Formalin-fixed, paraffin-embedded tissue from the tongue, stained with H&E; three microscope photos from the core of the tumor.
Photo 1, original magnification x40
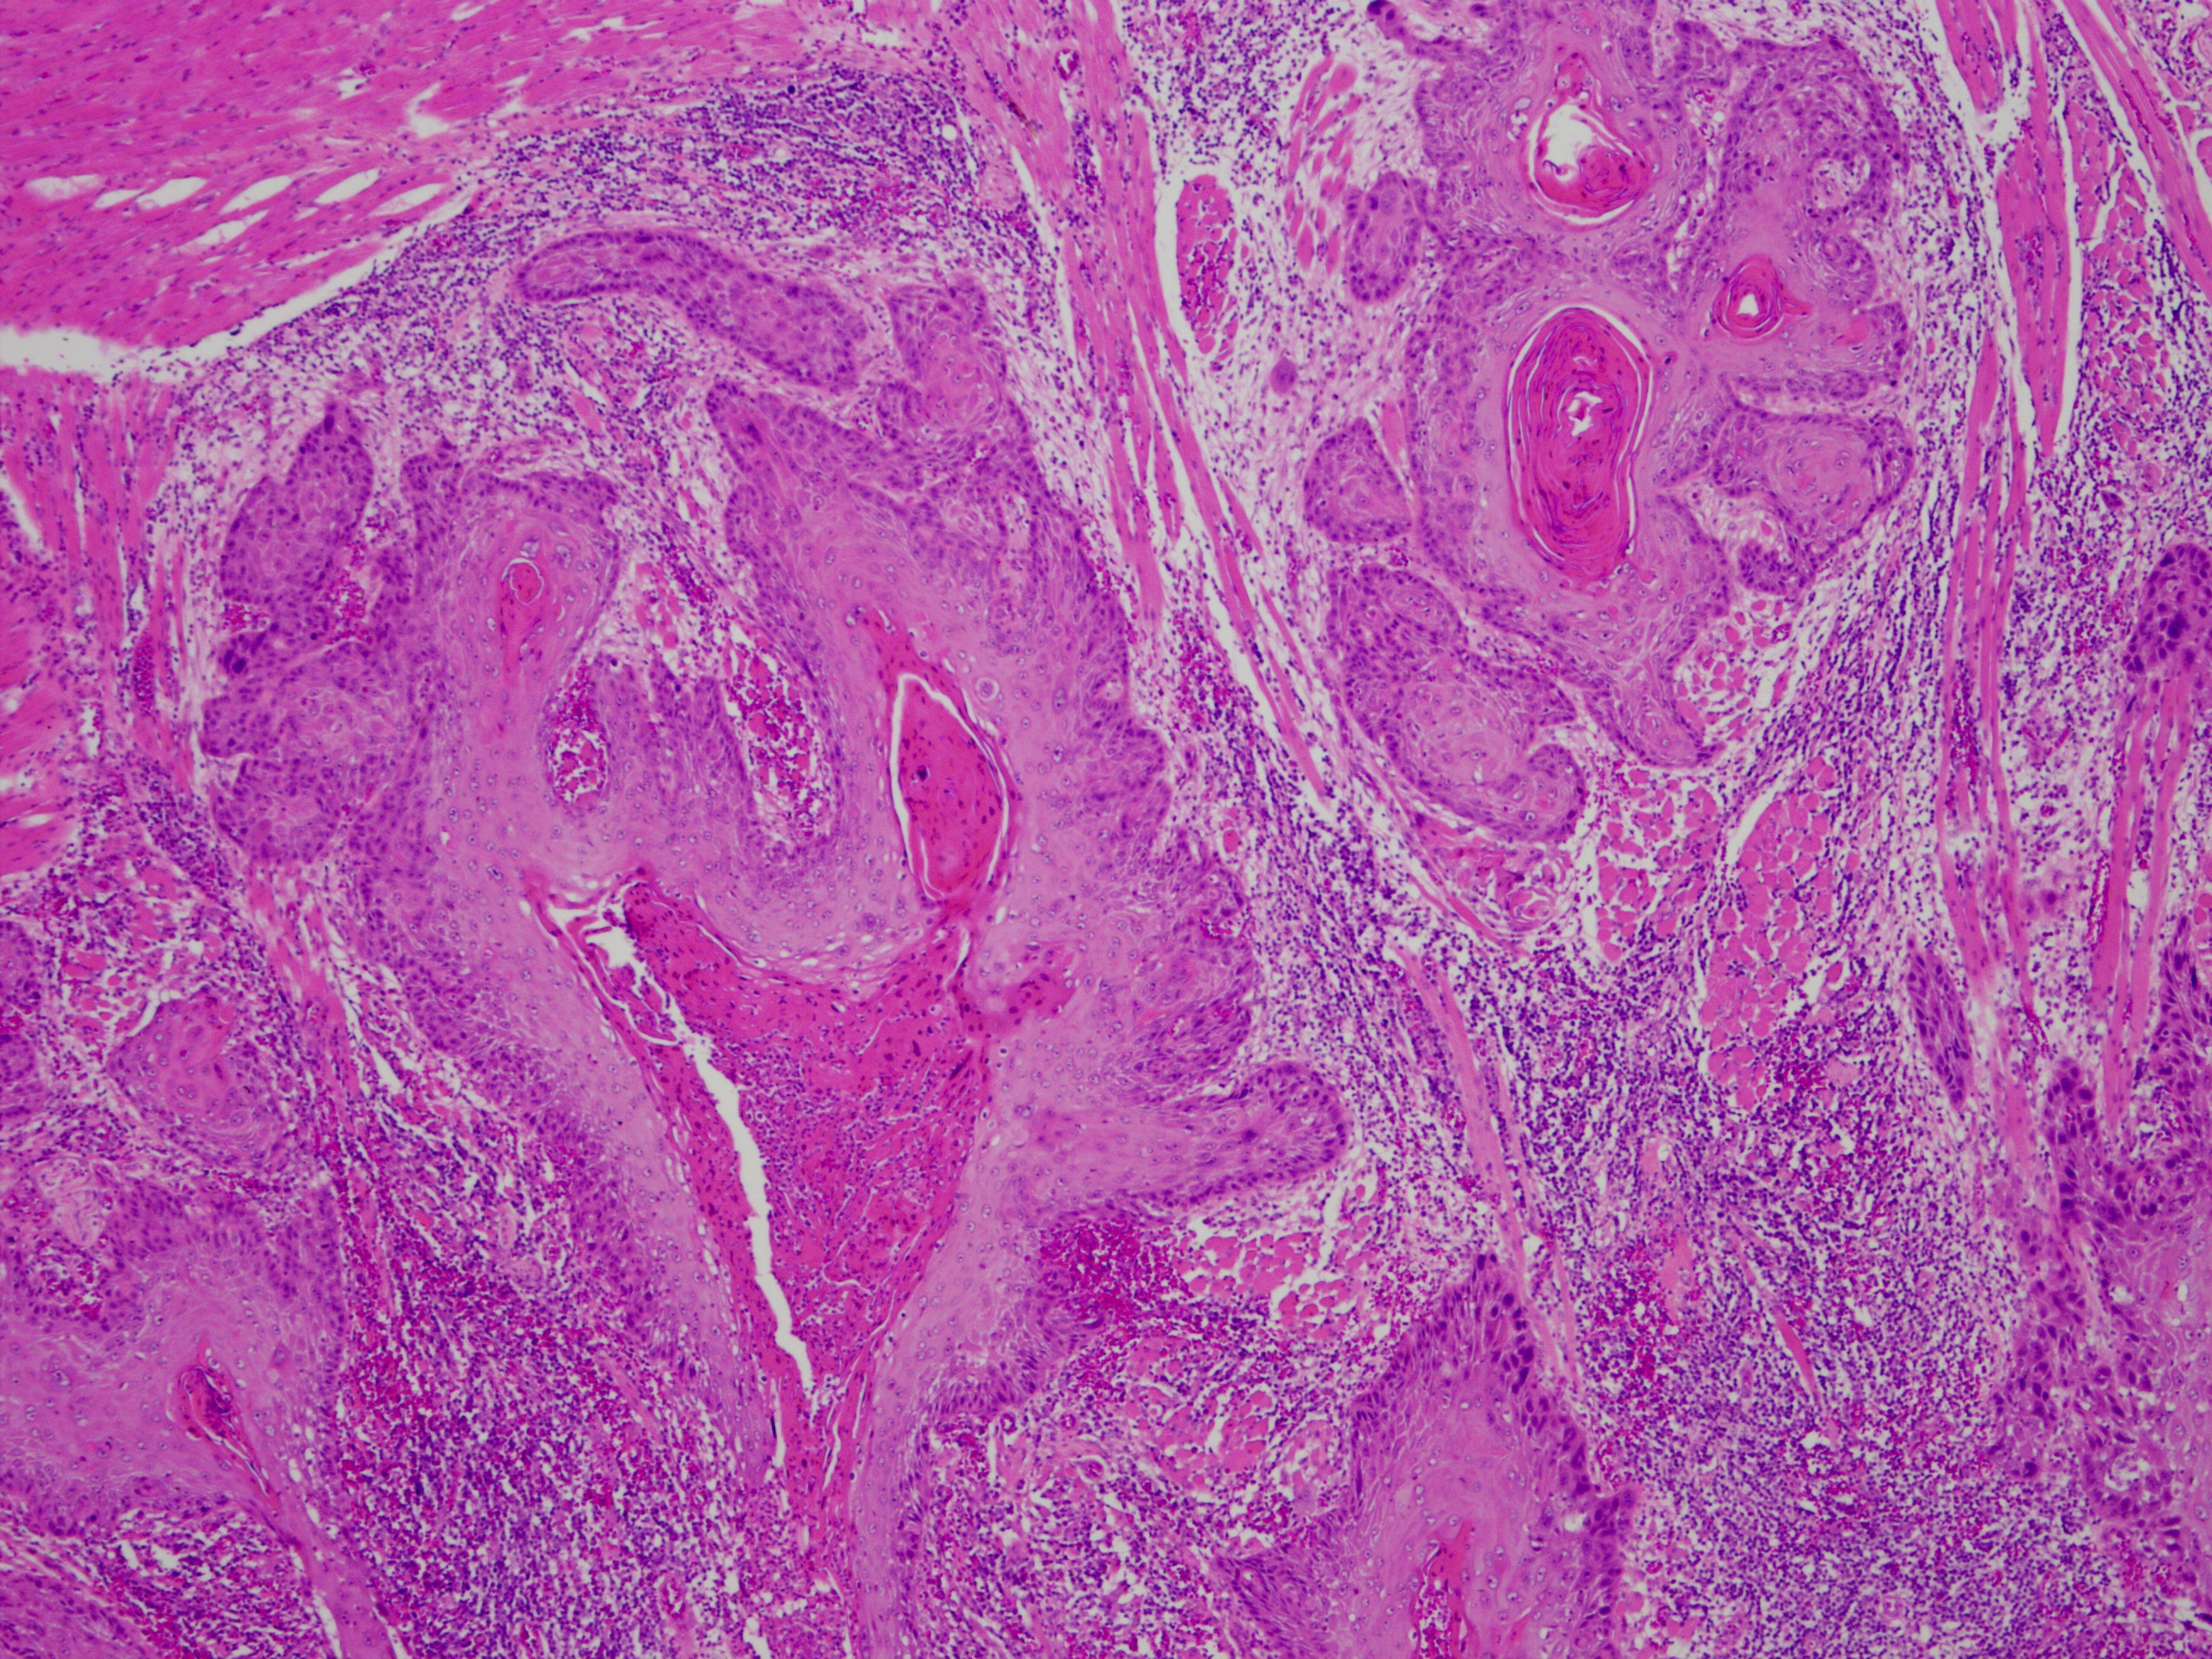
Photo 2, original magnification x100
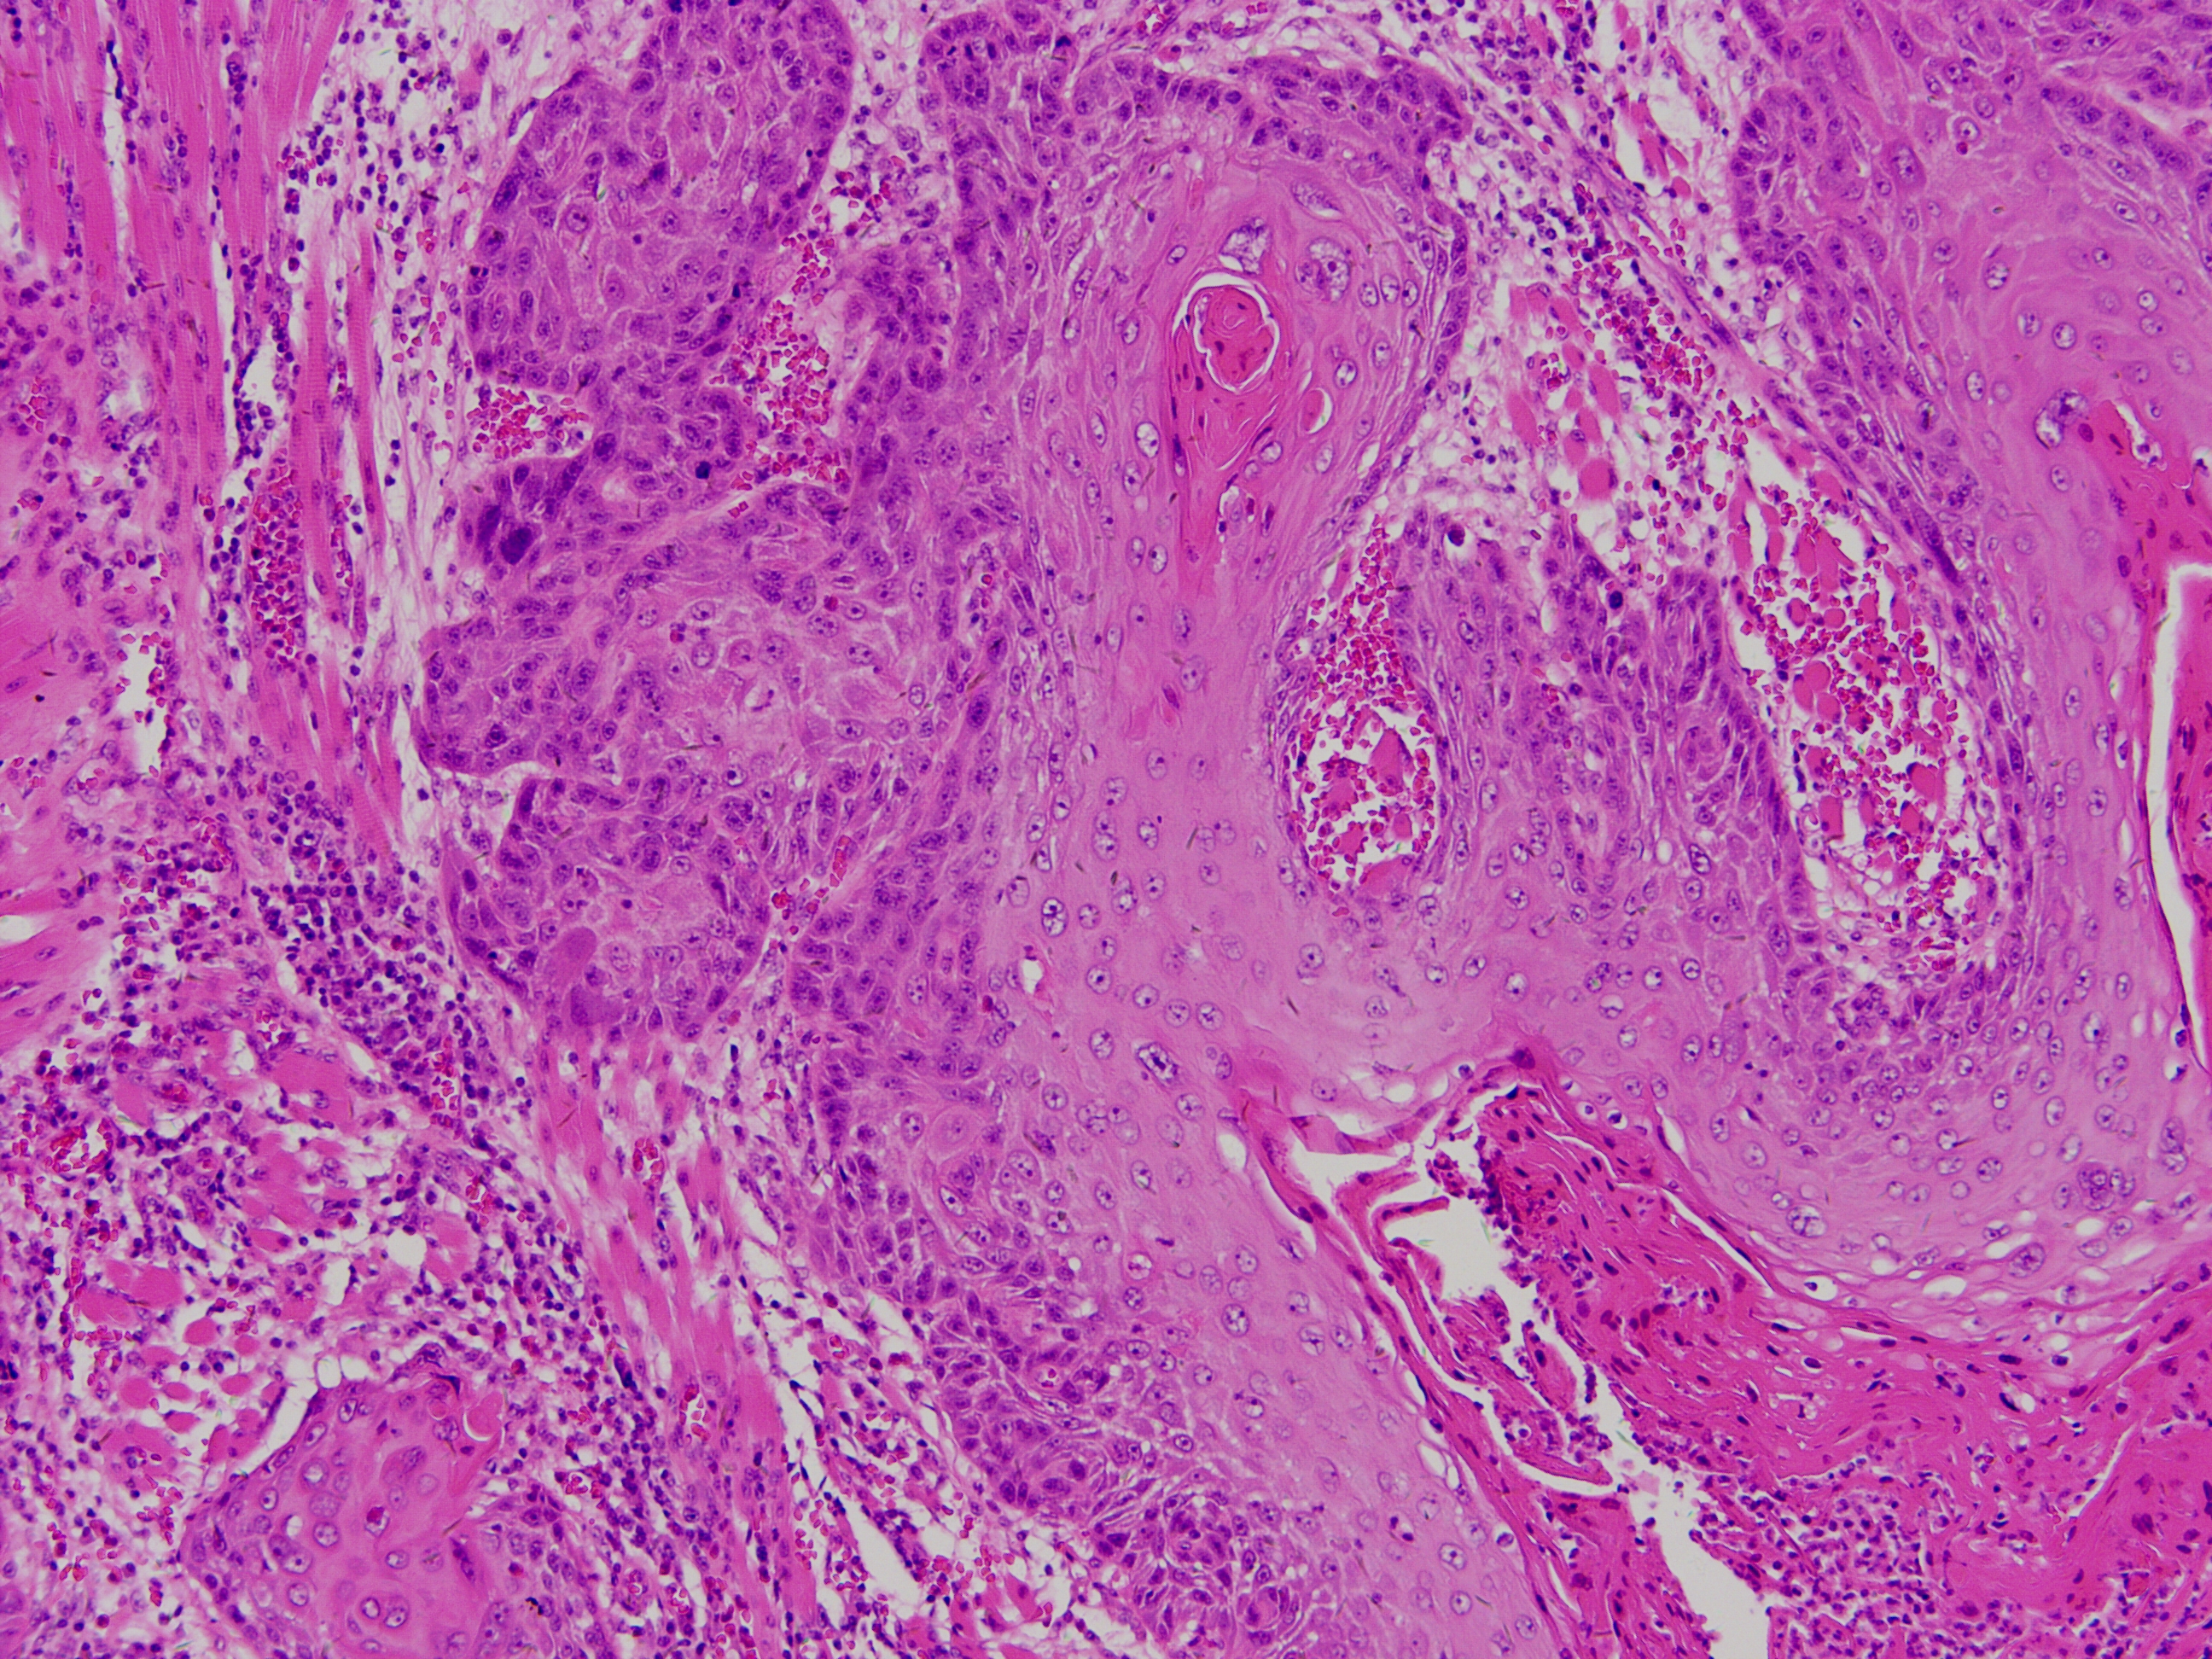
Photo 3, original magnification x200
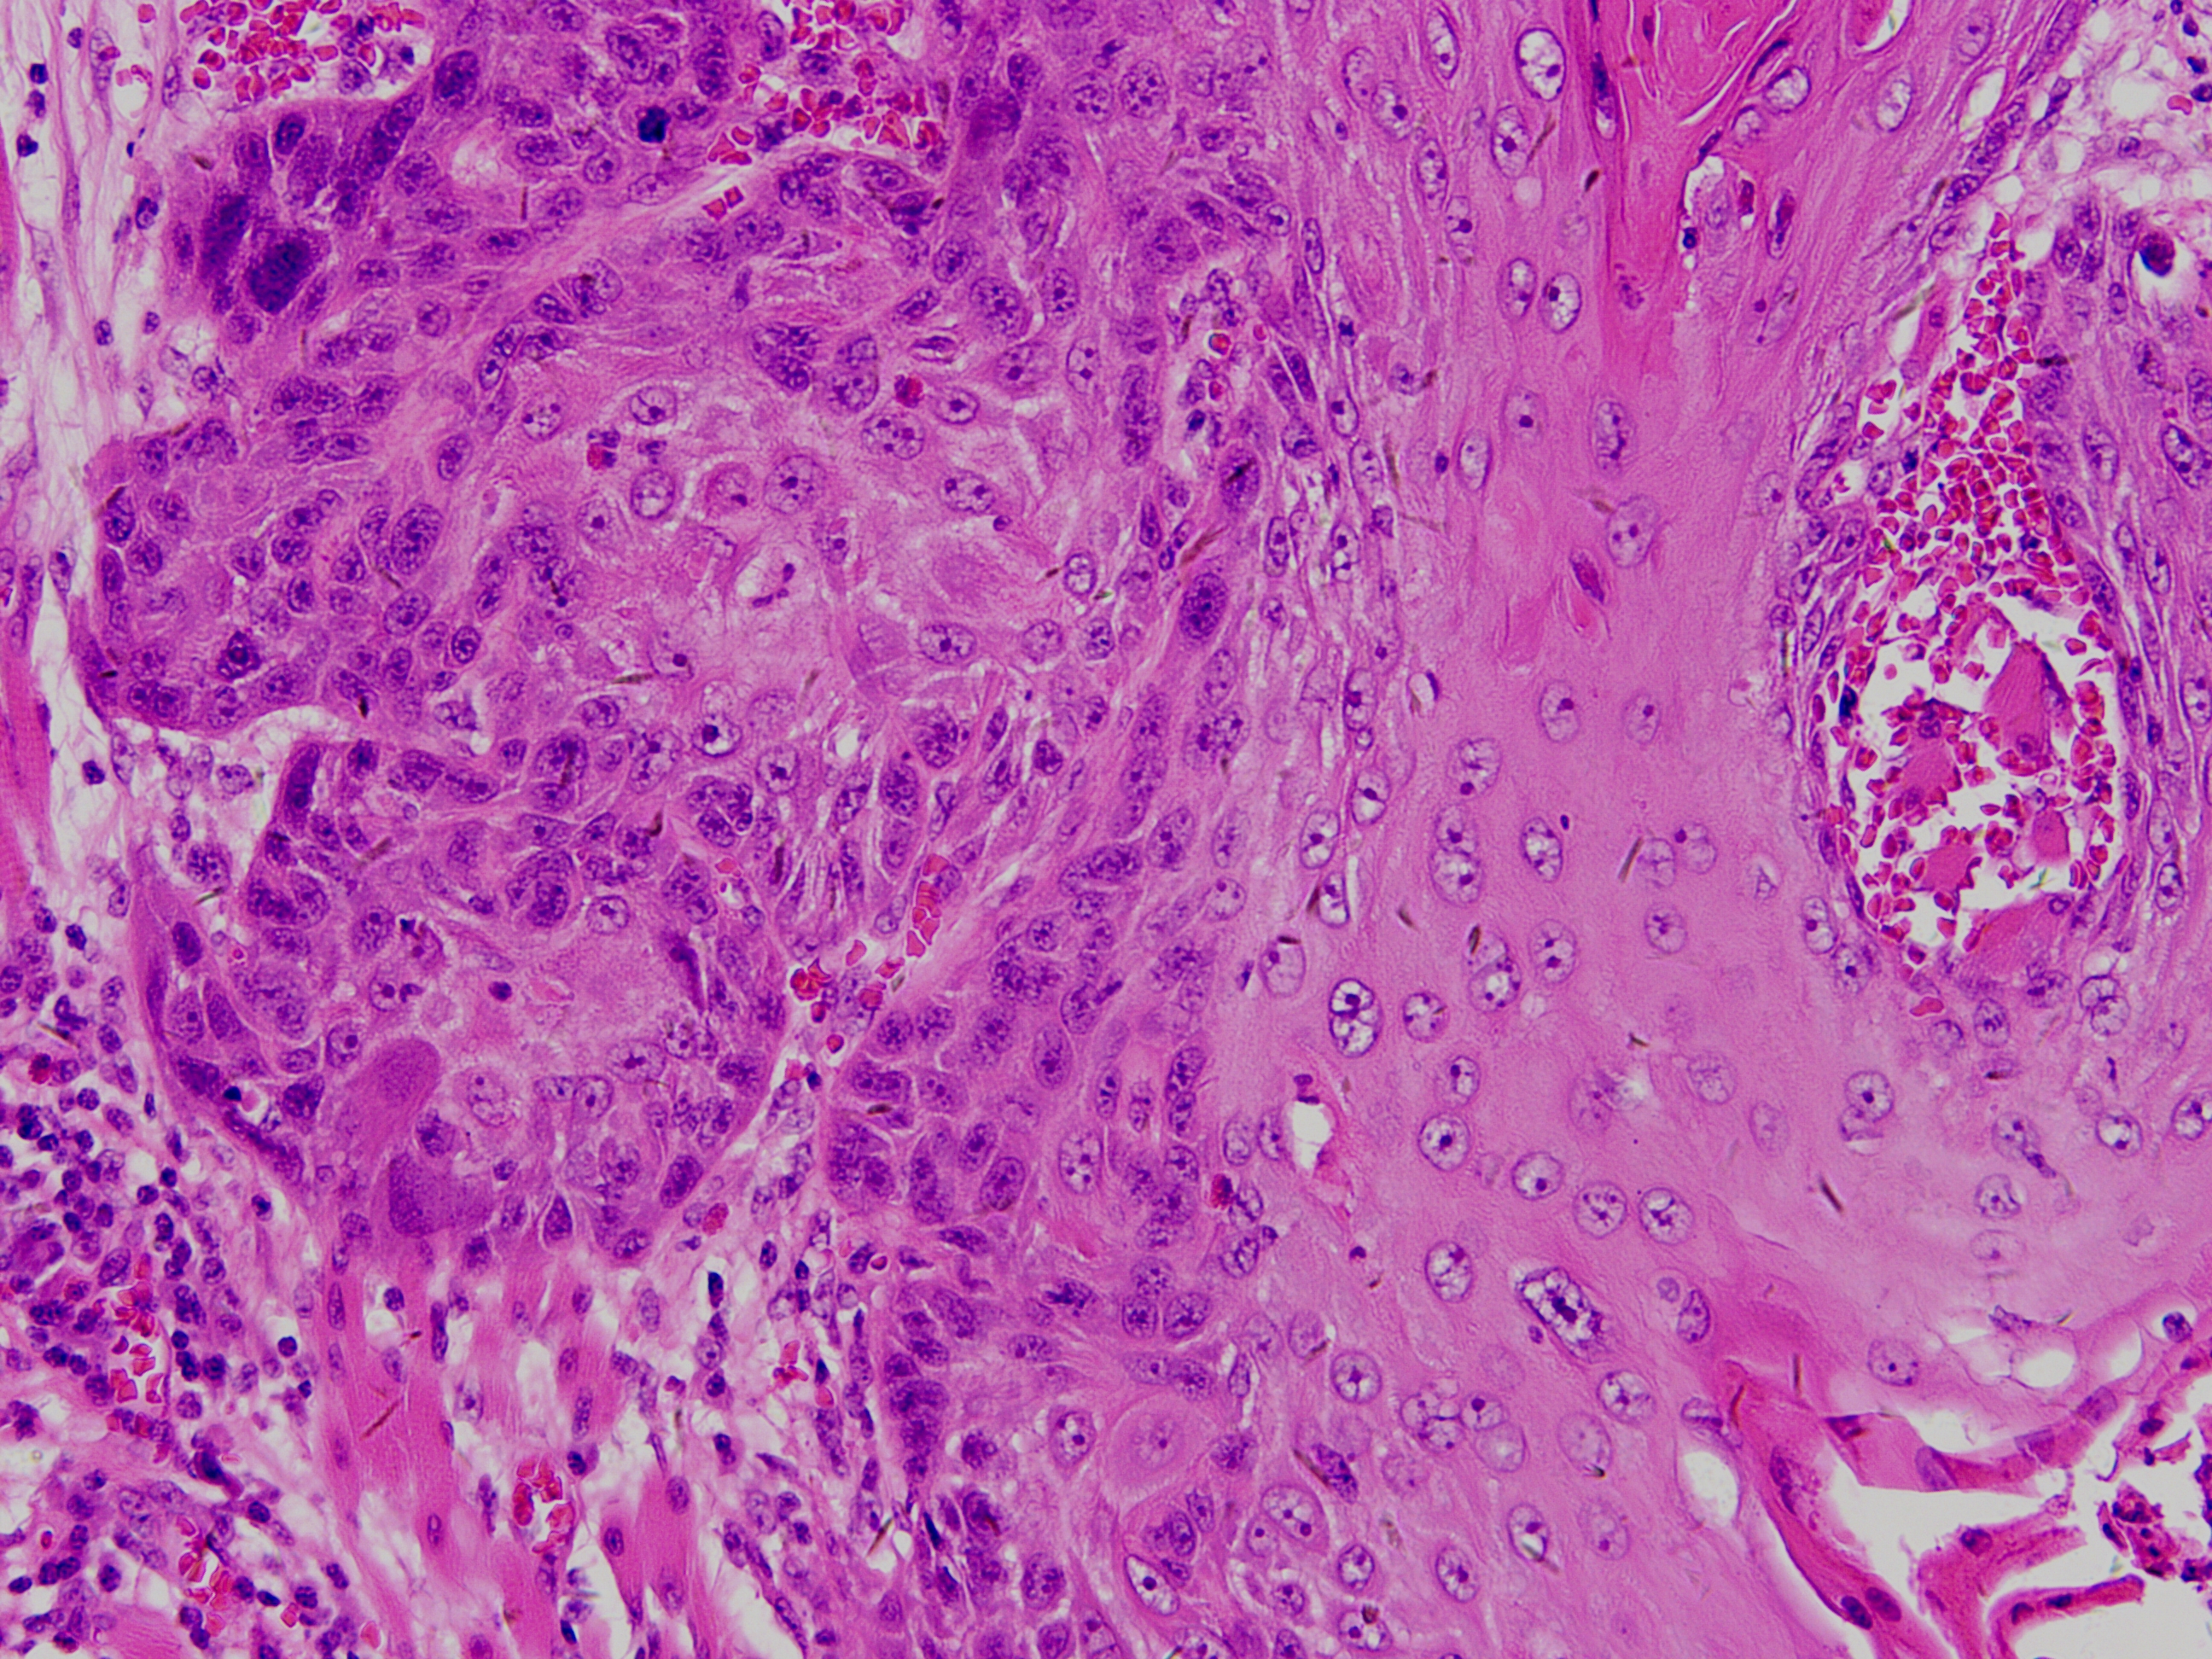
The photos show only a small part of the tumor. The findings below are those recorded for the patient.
Pathology gave a diagnosis of moderately differentiated oral squamous cell carcinoma. The record shows no vascular invasion, perineural invasion or metastasis to head and neck lymph nodes. The resection margin was clear of tumor.